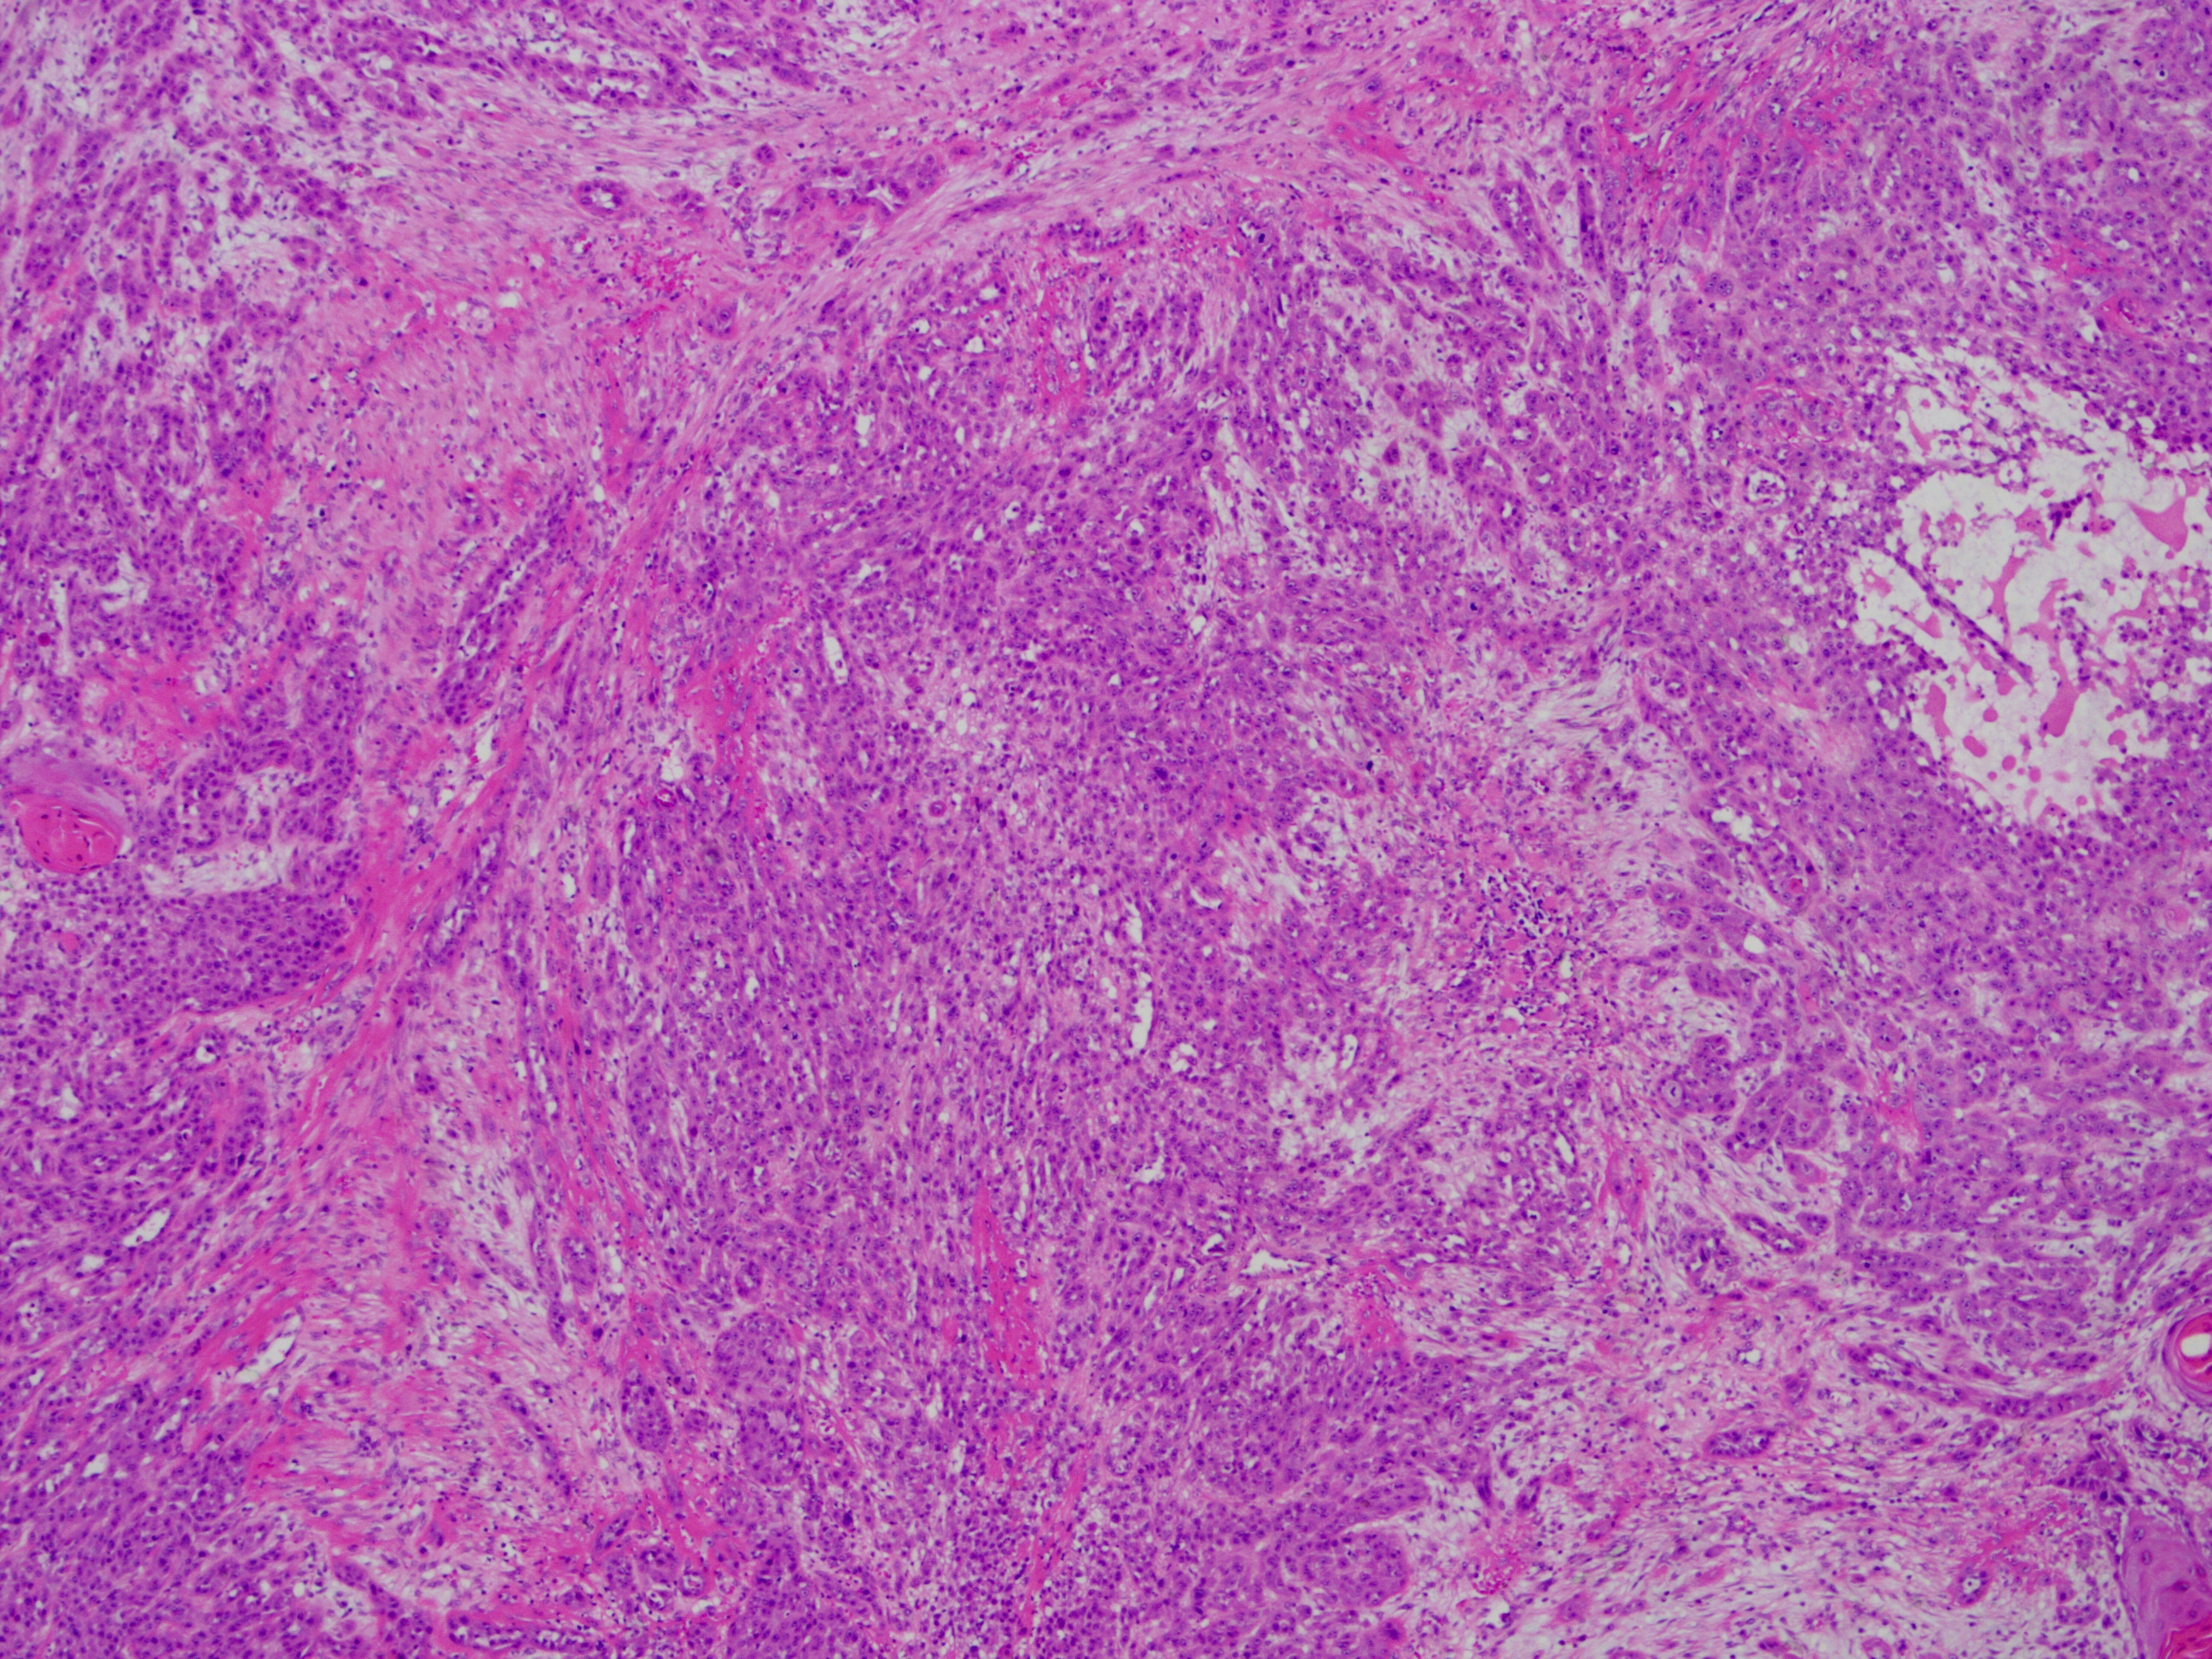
(H&E, original magnification ×40)
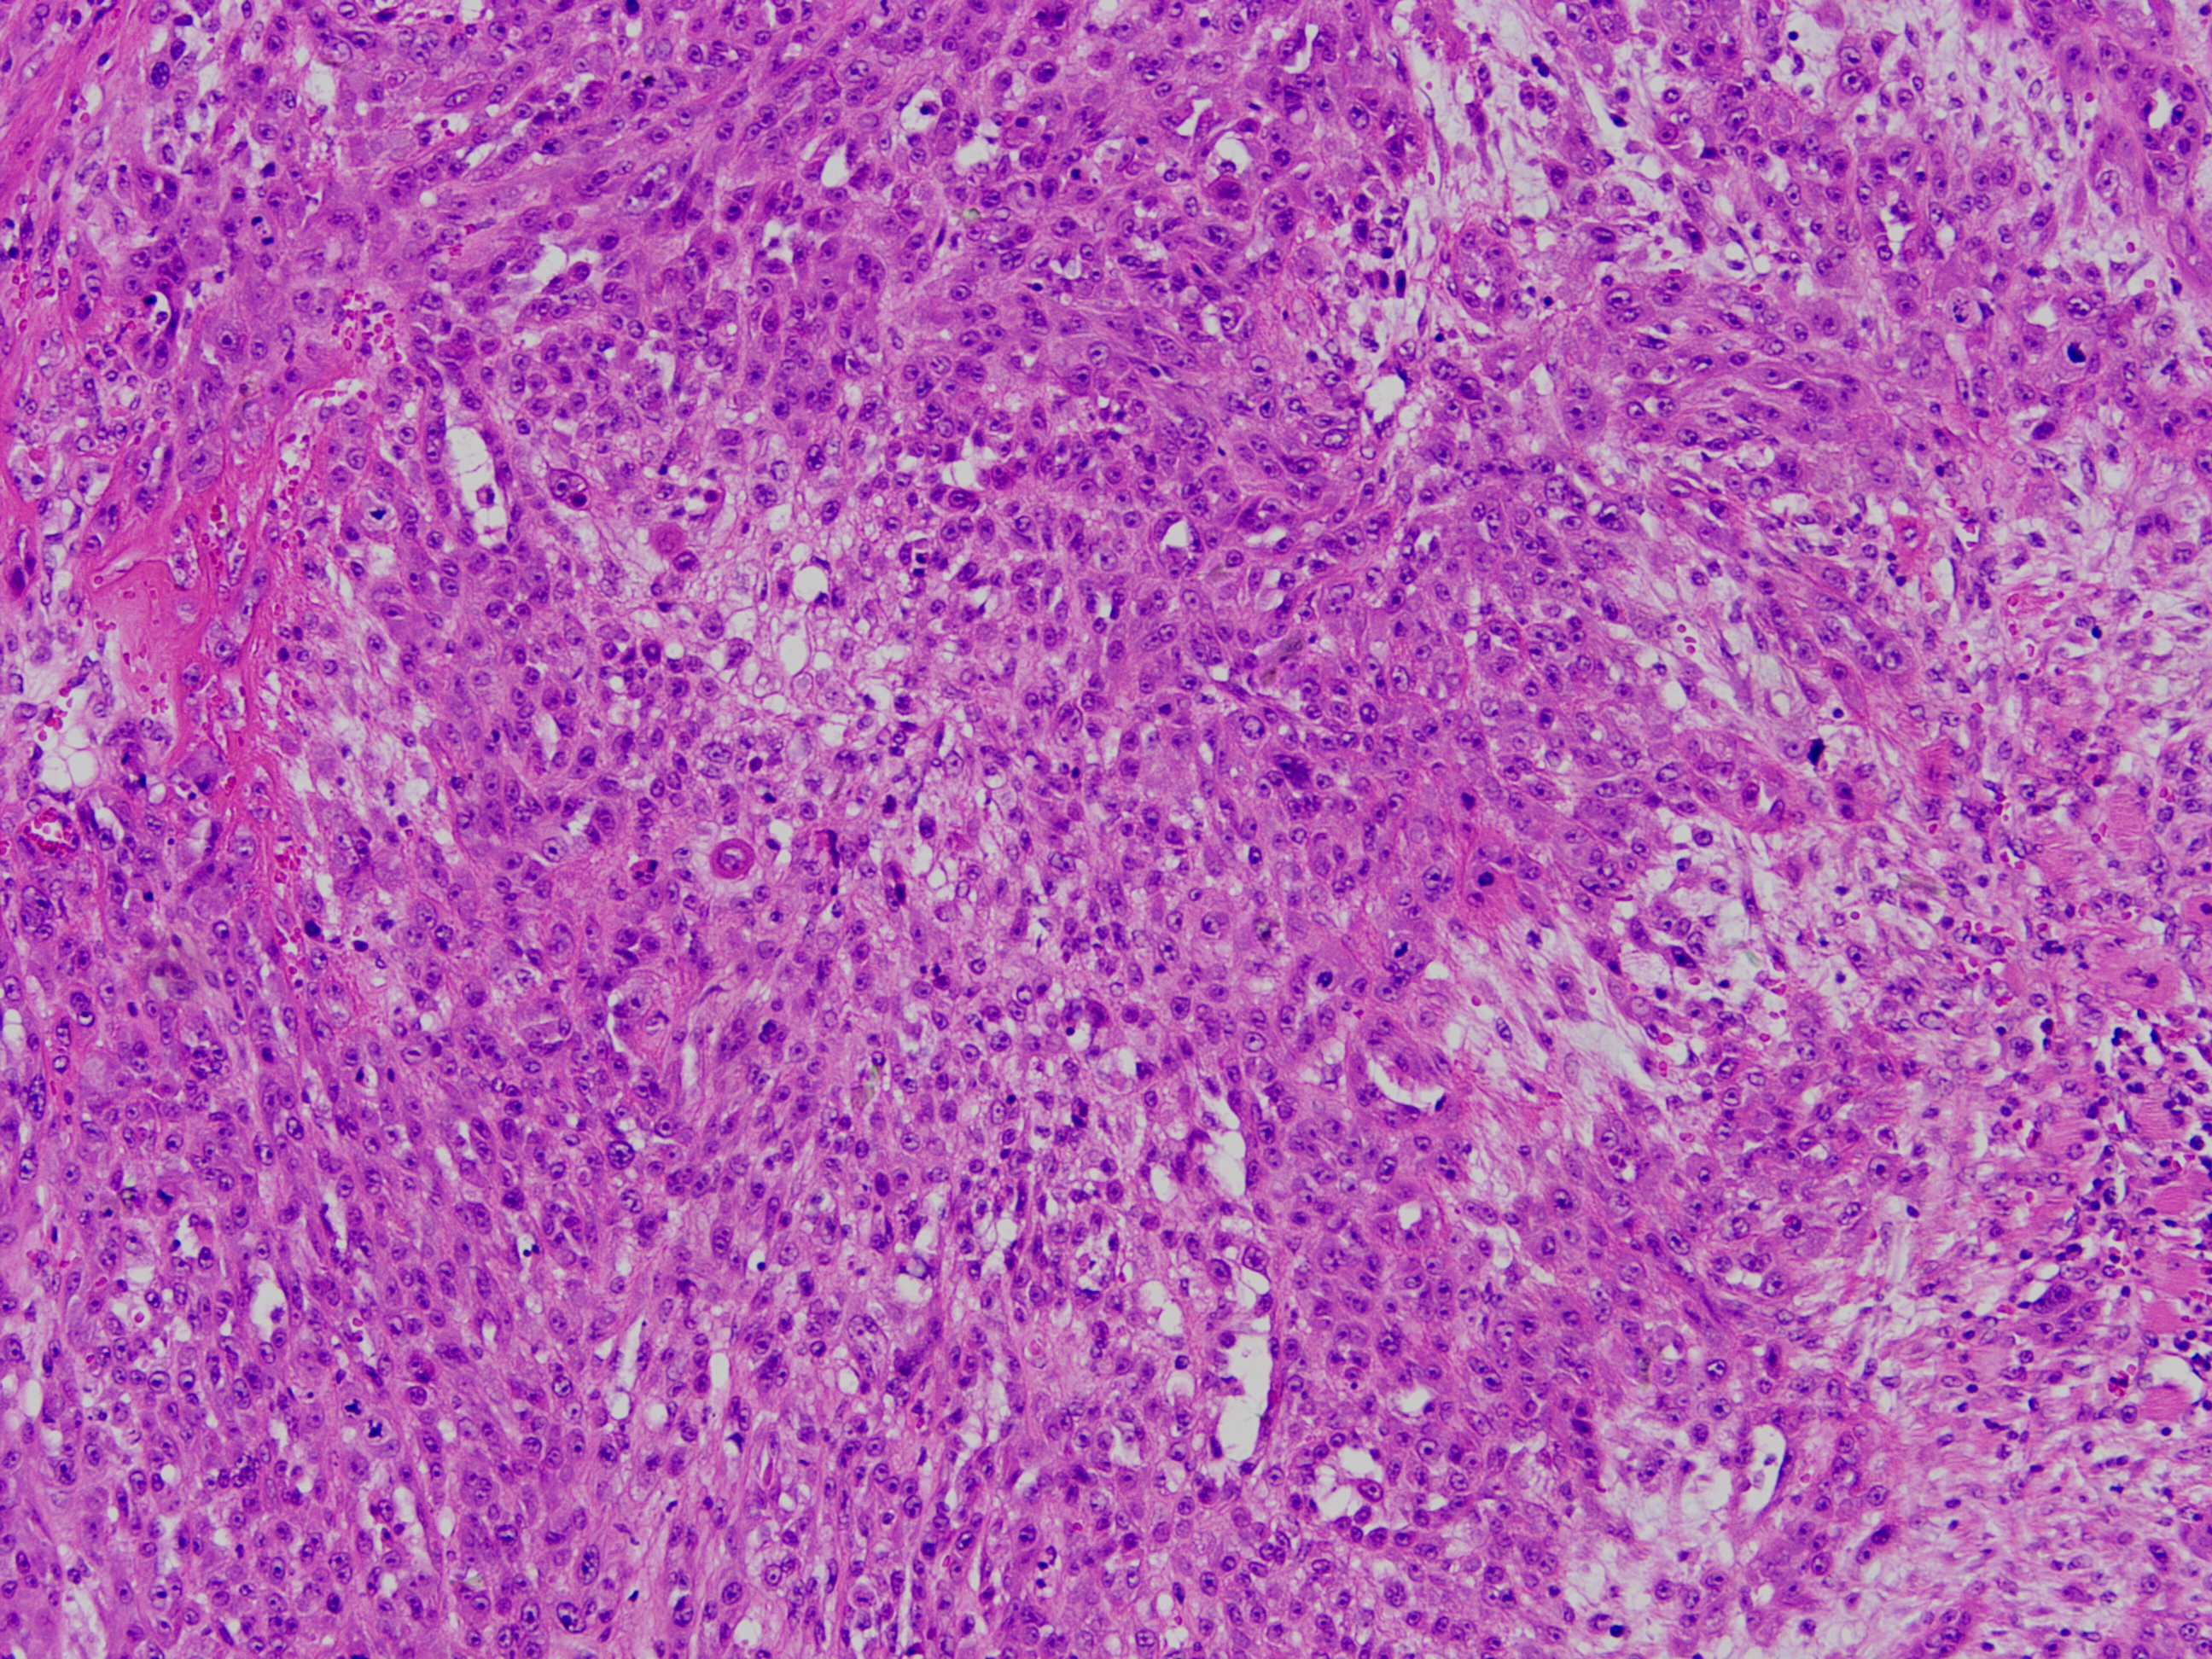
(H&E, original magnification ×100)
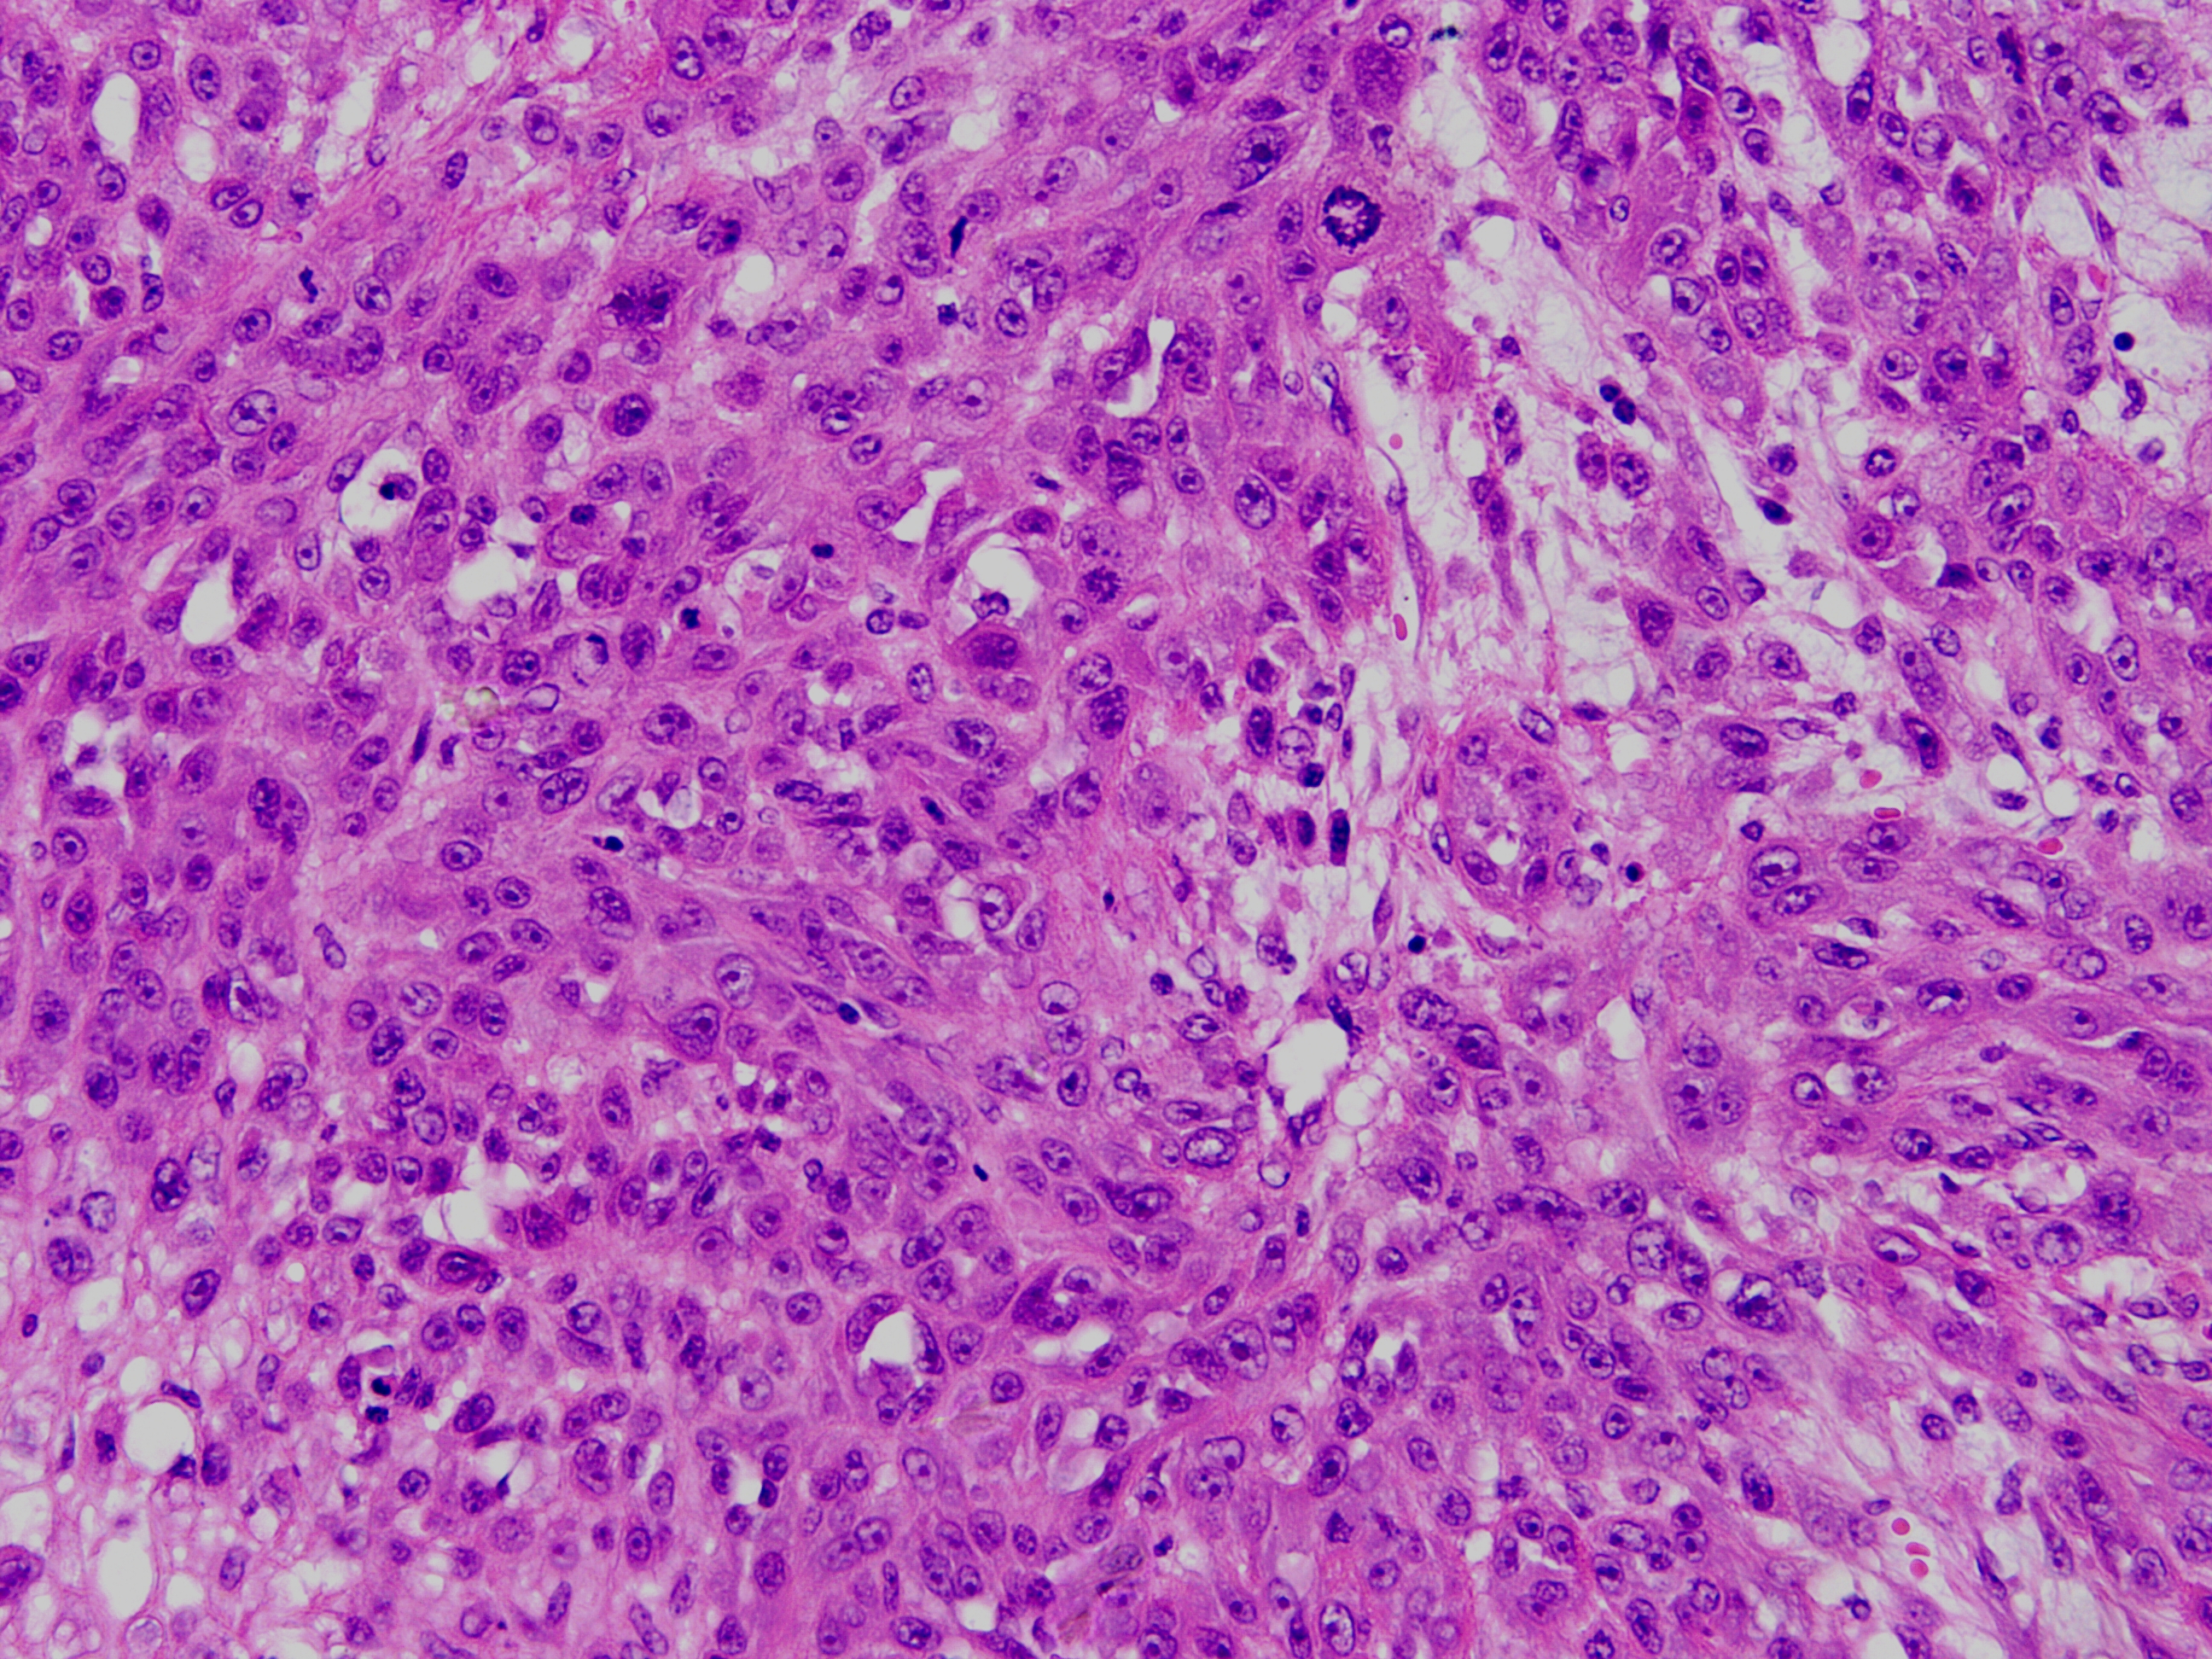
(H&E, original magnification ×200)
Hematoxylin and eosin section from the tongue, with the tumor core photographed through the microscope.
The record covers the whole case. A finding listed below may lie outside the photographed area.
Pathology gave a diagnosis of oral squamous cell carcinoma, poorly differentiated. The record also documents lymph node metastasis. There is no record of perineural invasion or vascular invasion. The record gives the resection margin as negative.